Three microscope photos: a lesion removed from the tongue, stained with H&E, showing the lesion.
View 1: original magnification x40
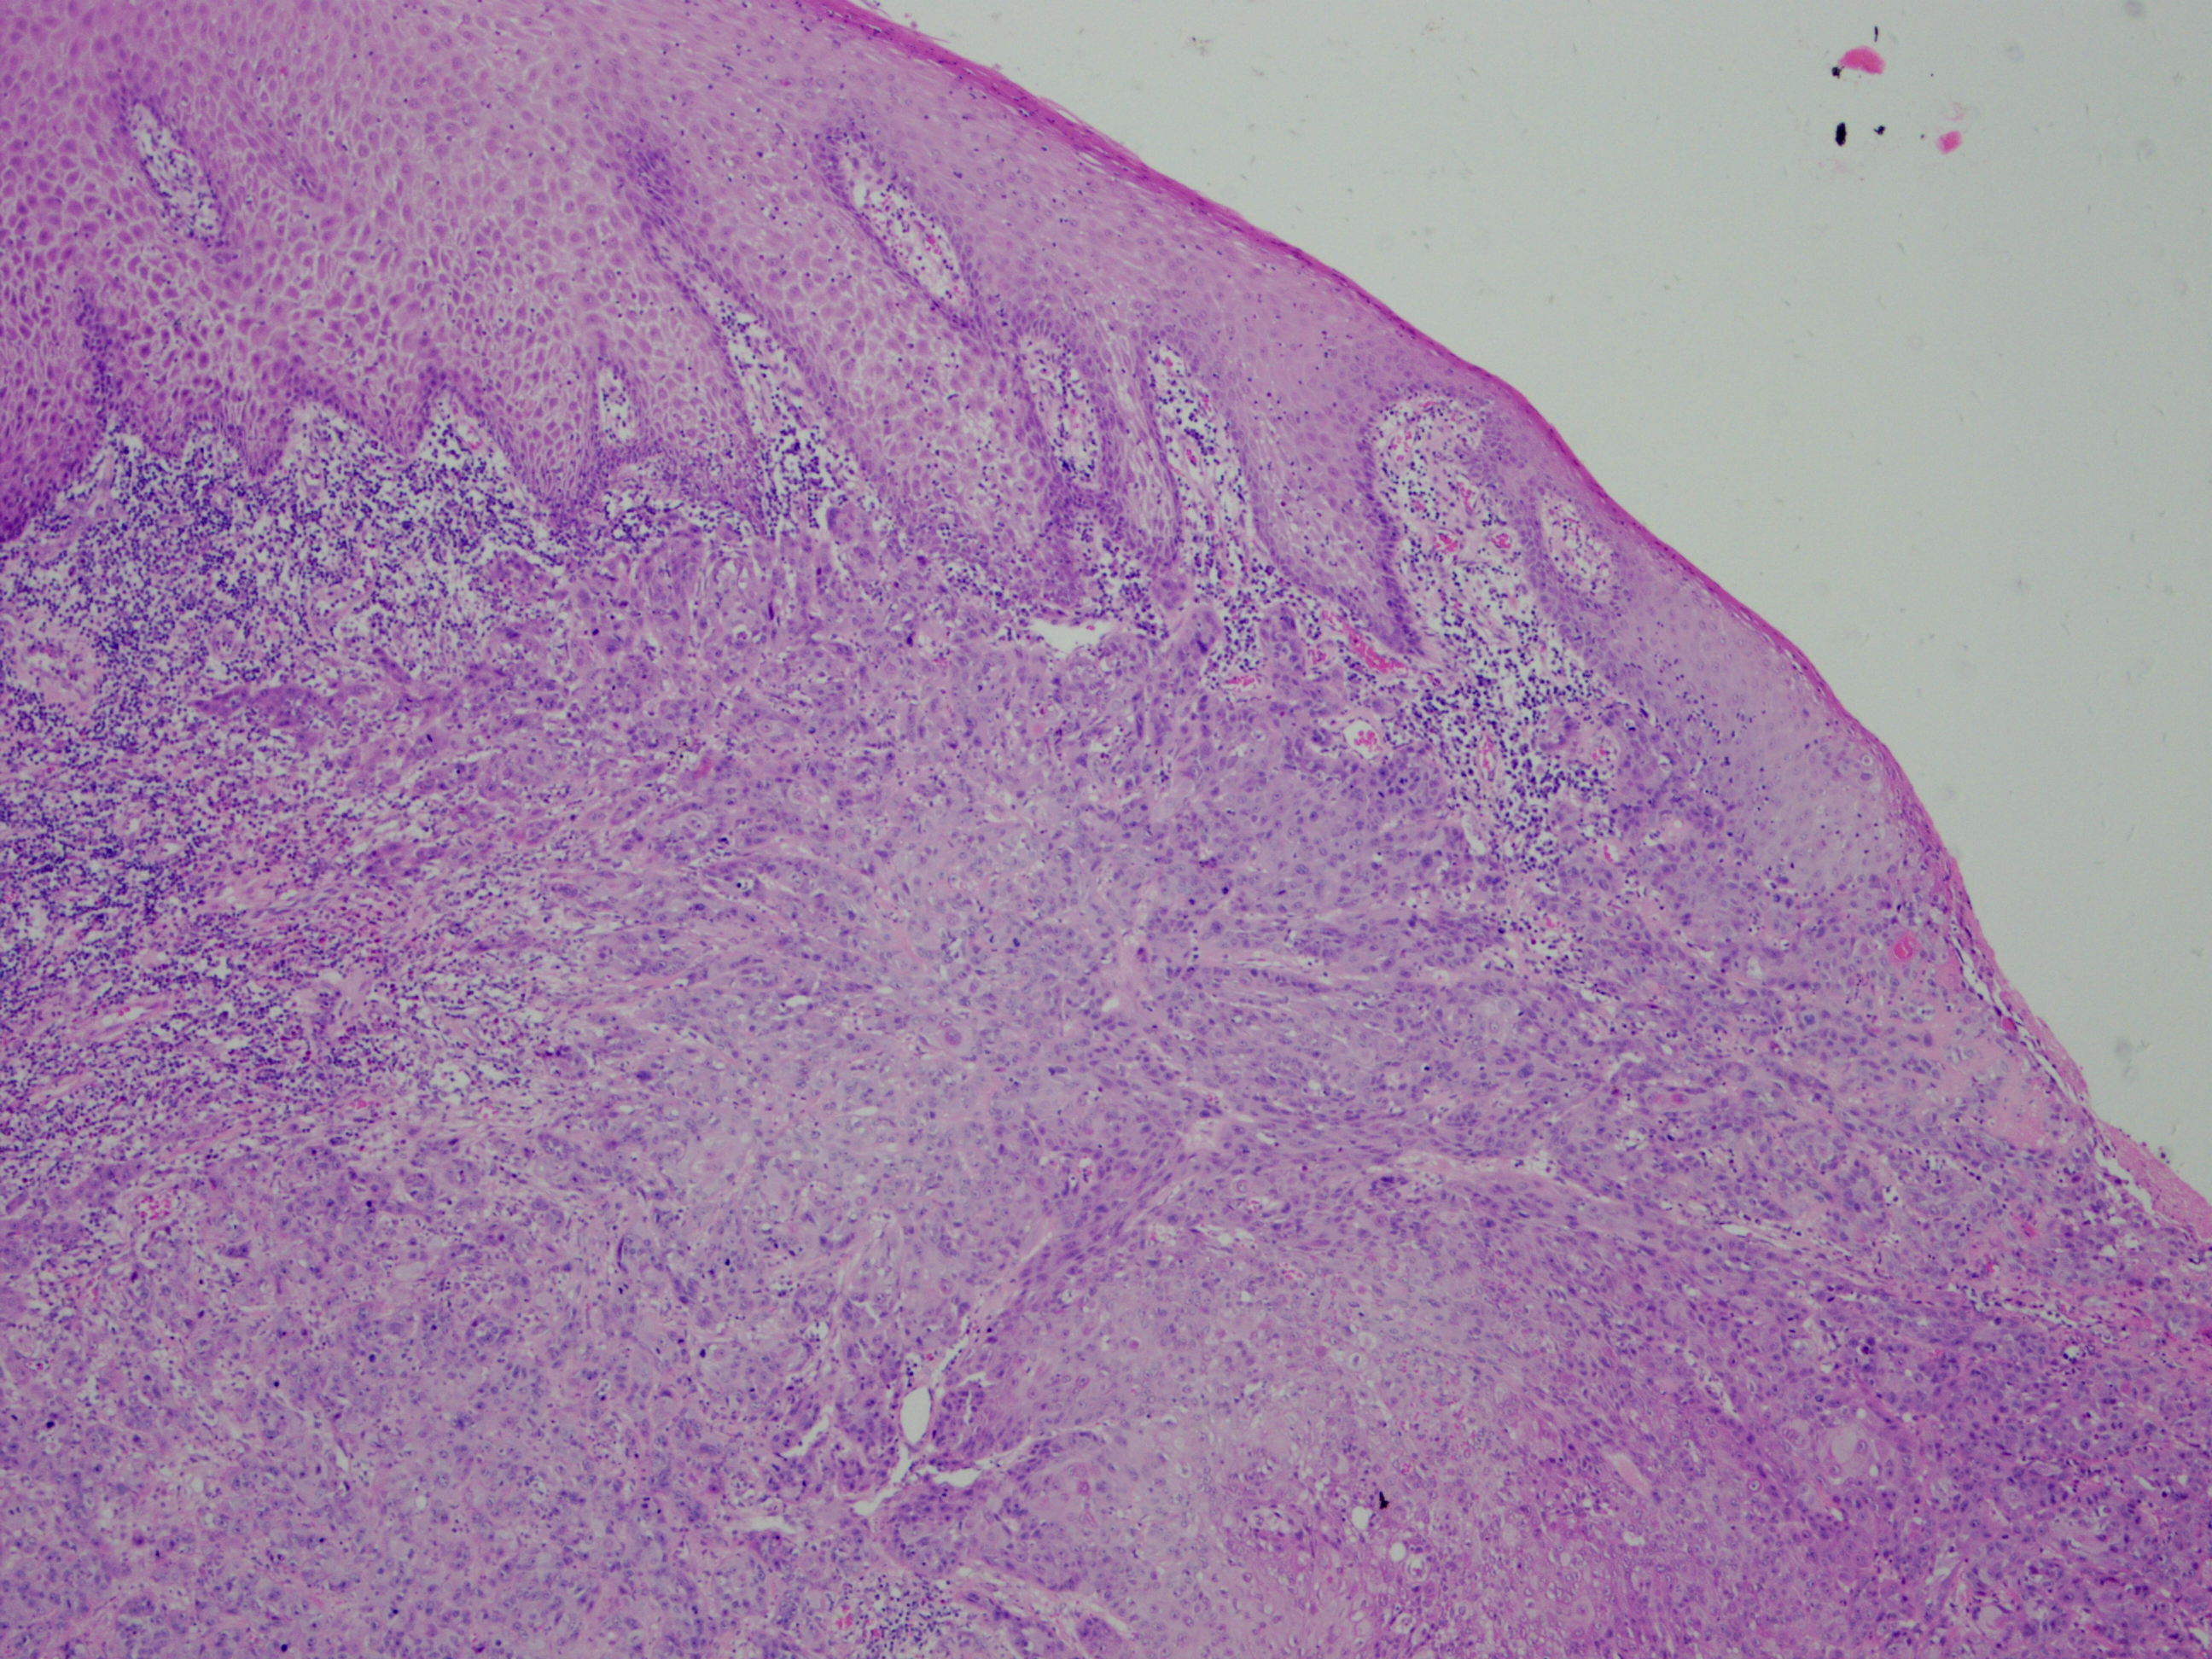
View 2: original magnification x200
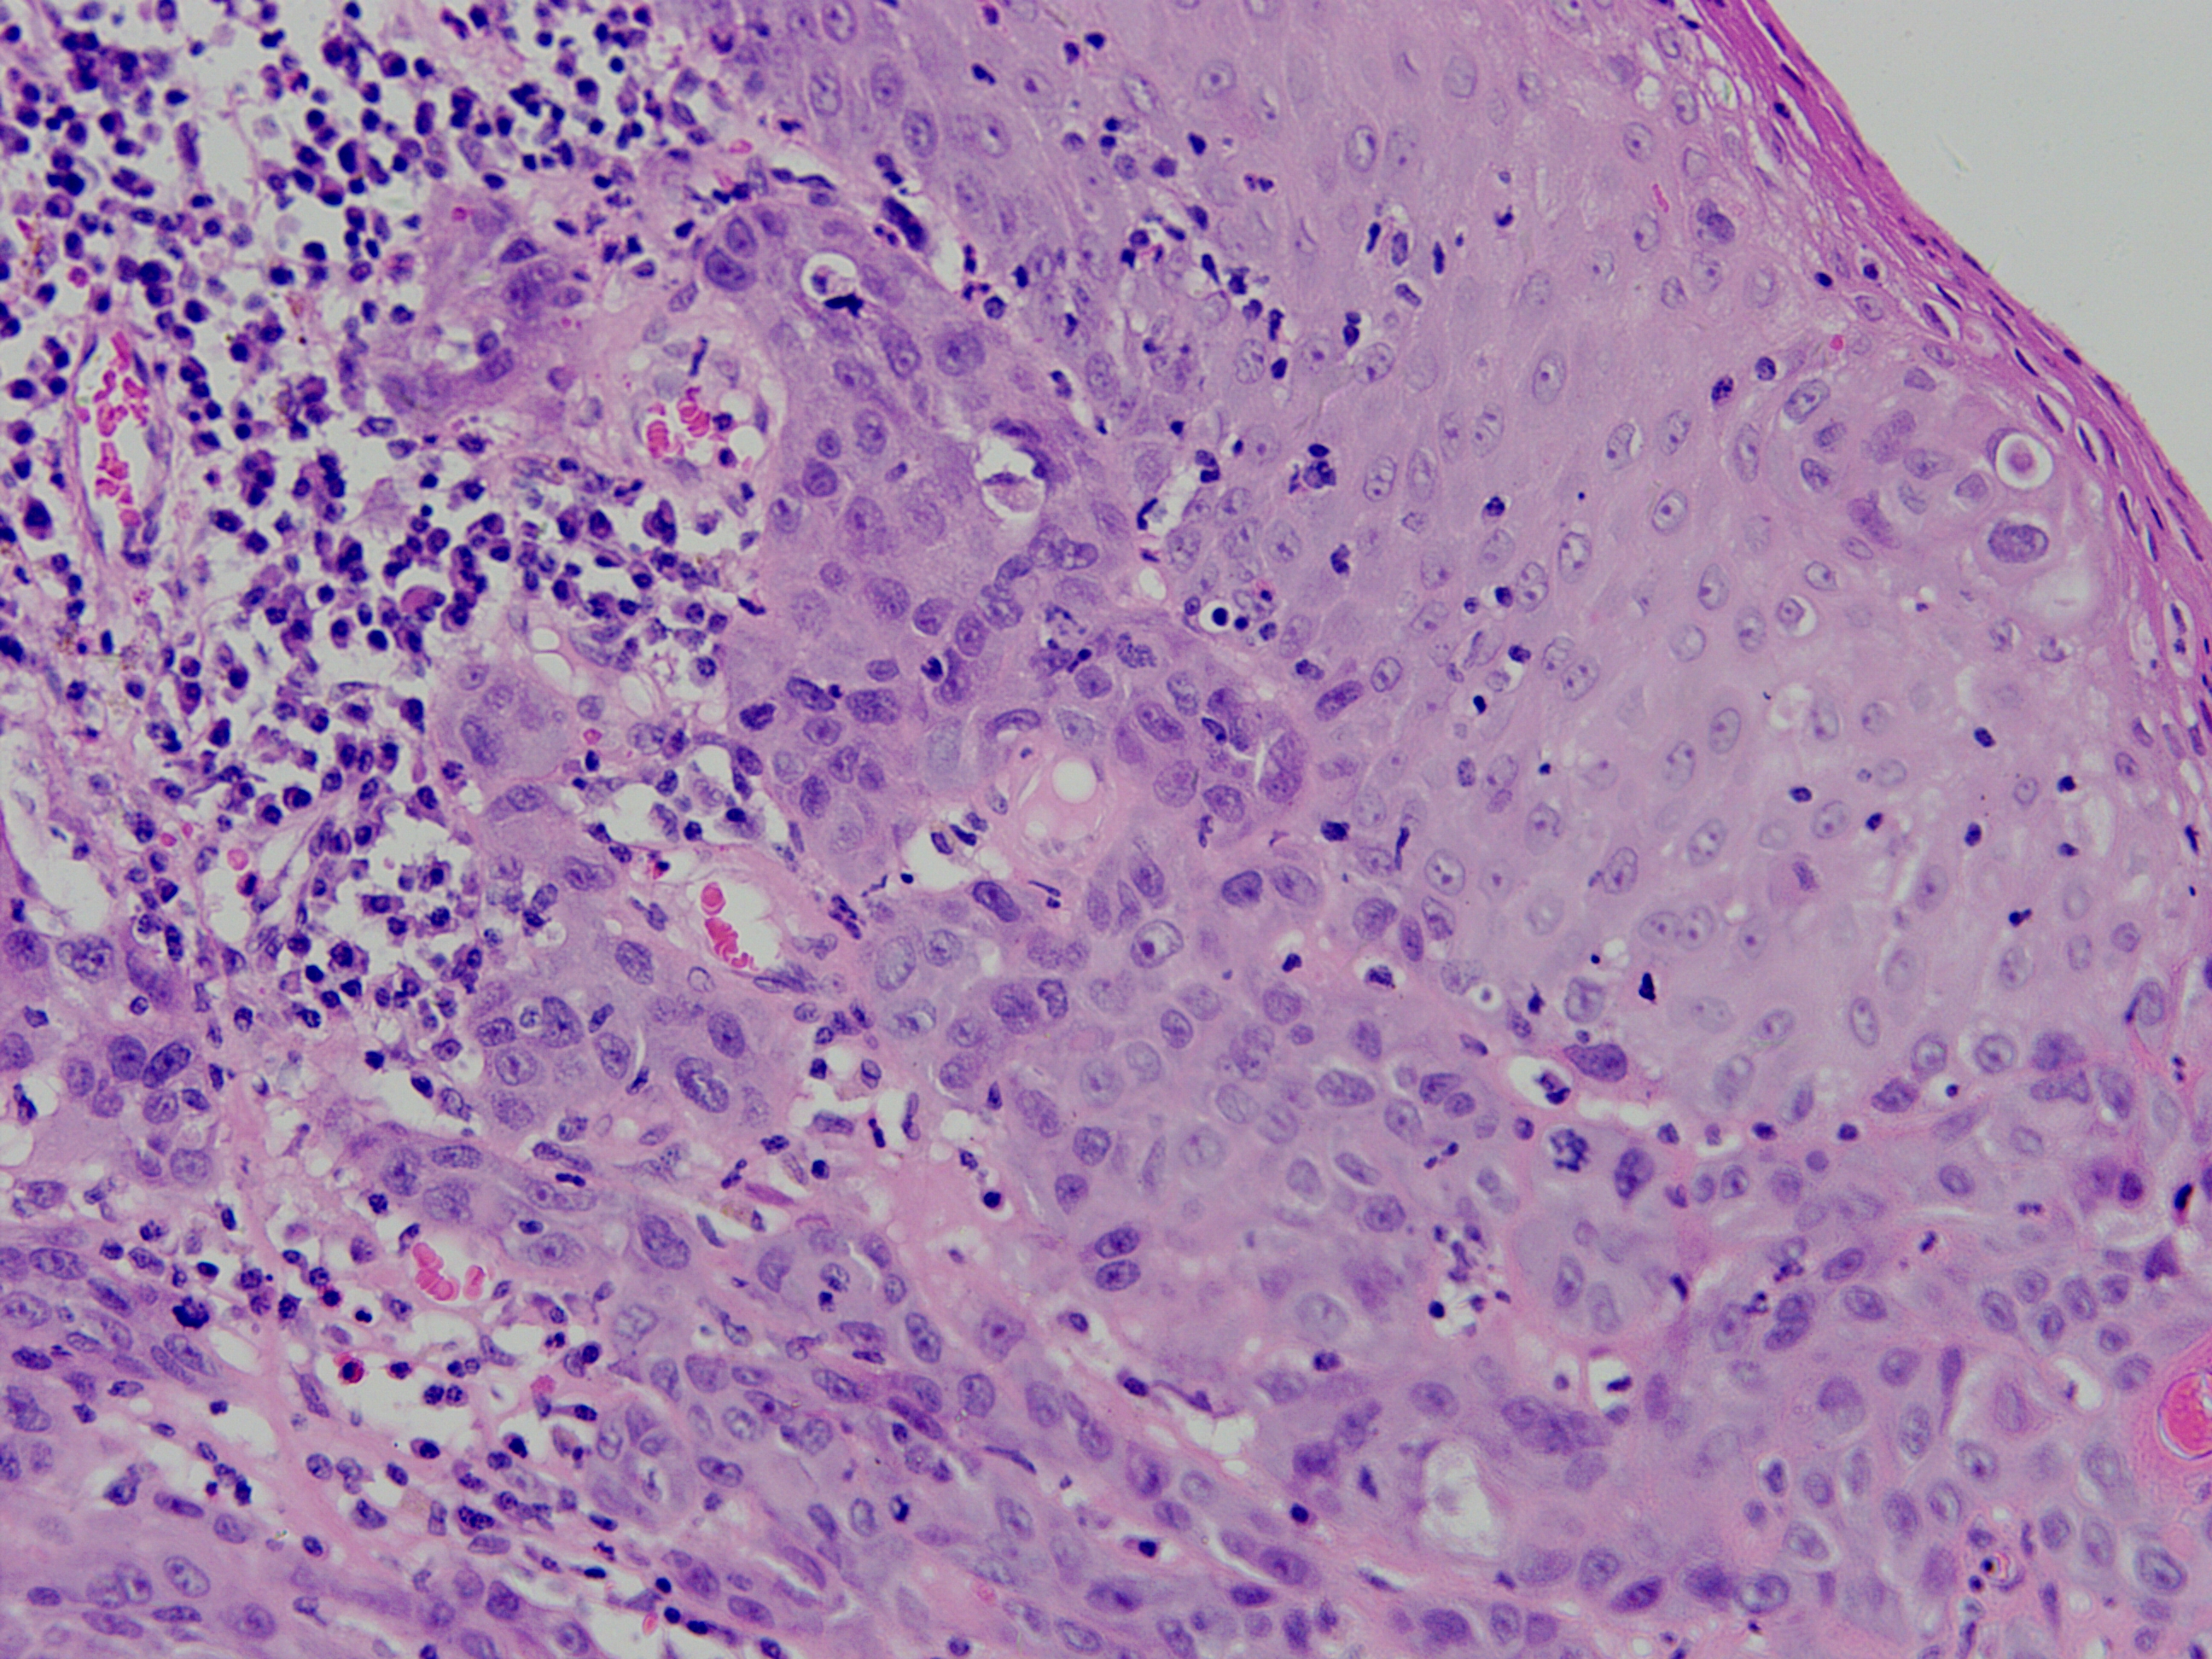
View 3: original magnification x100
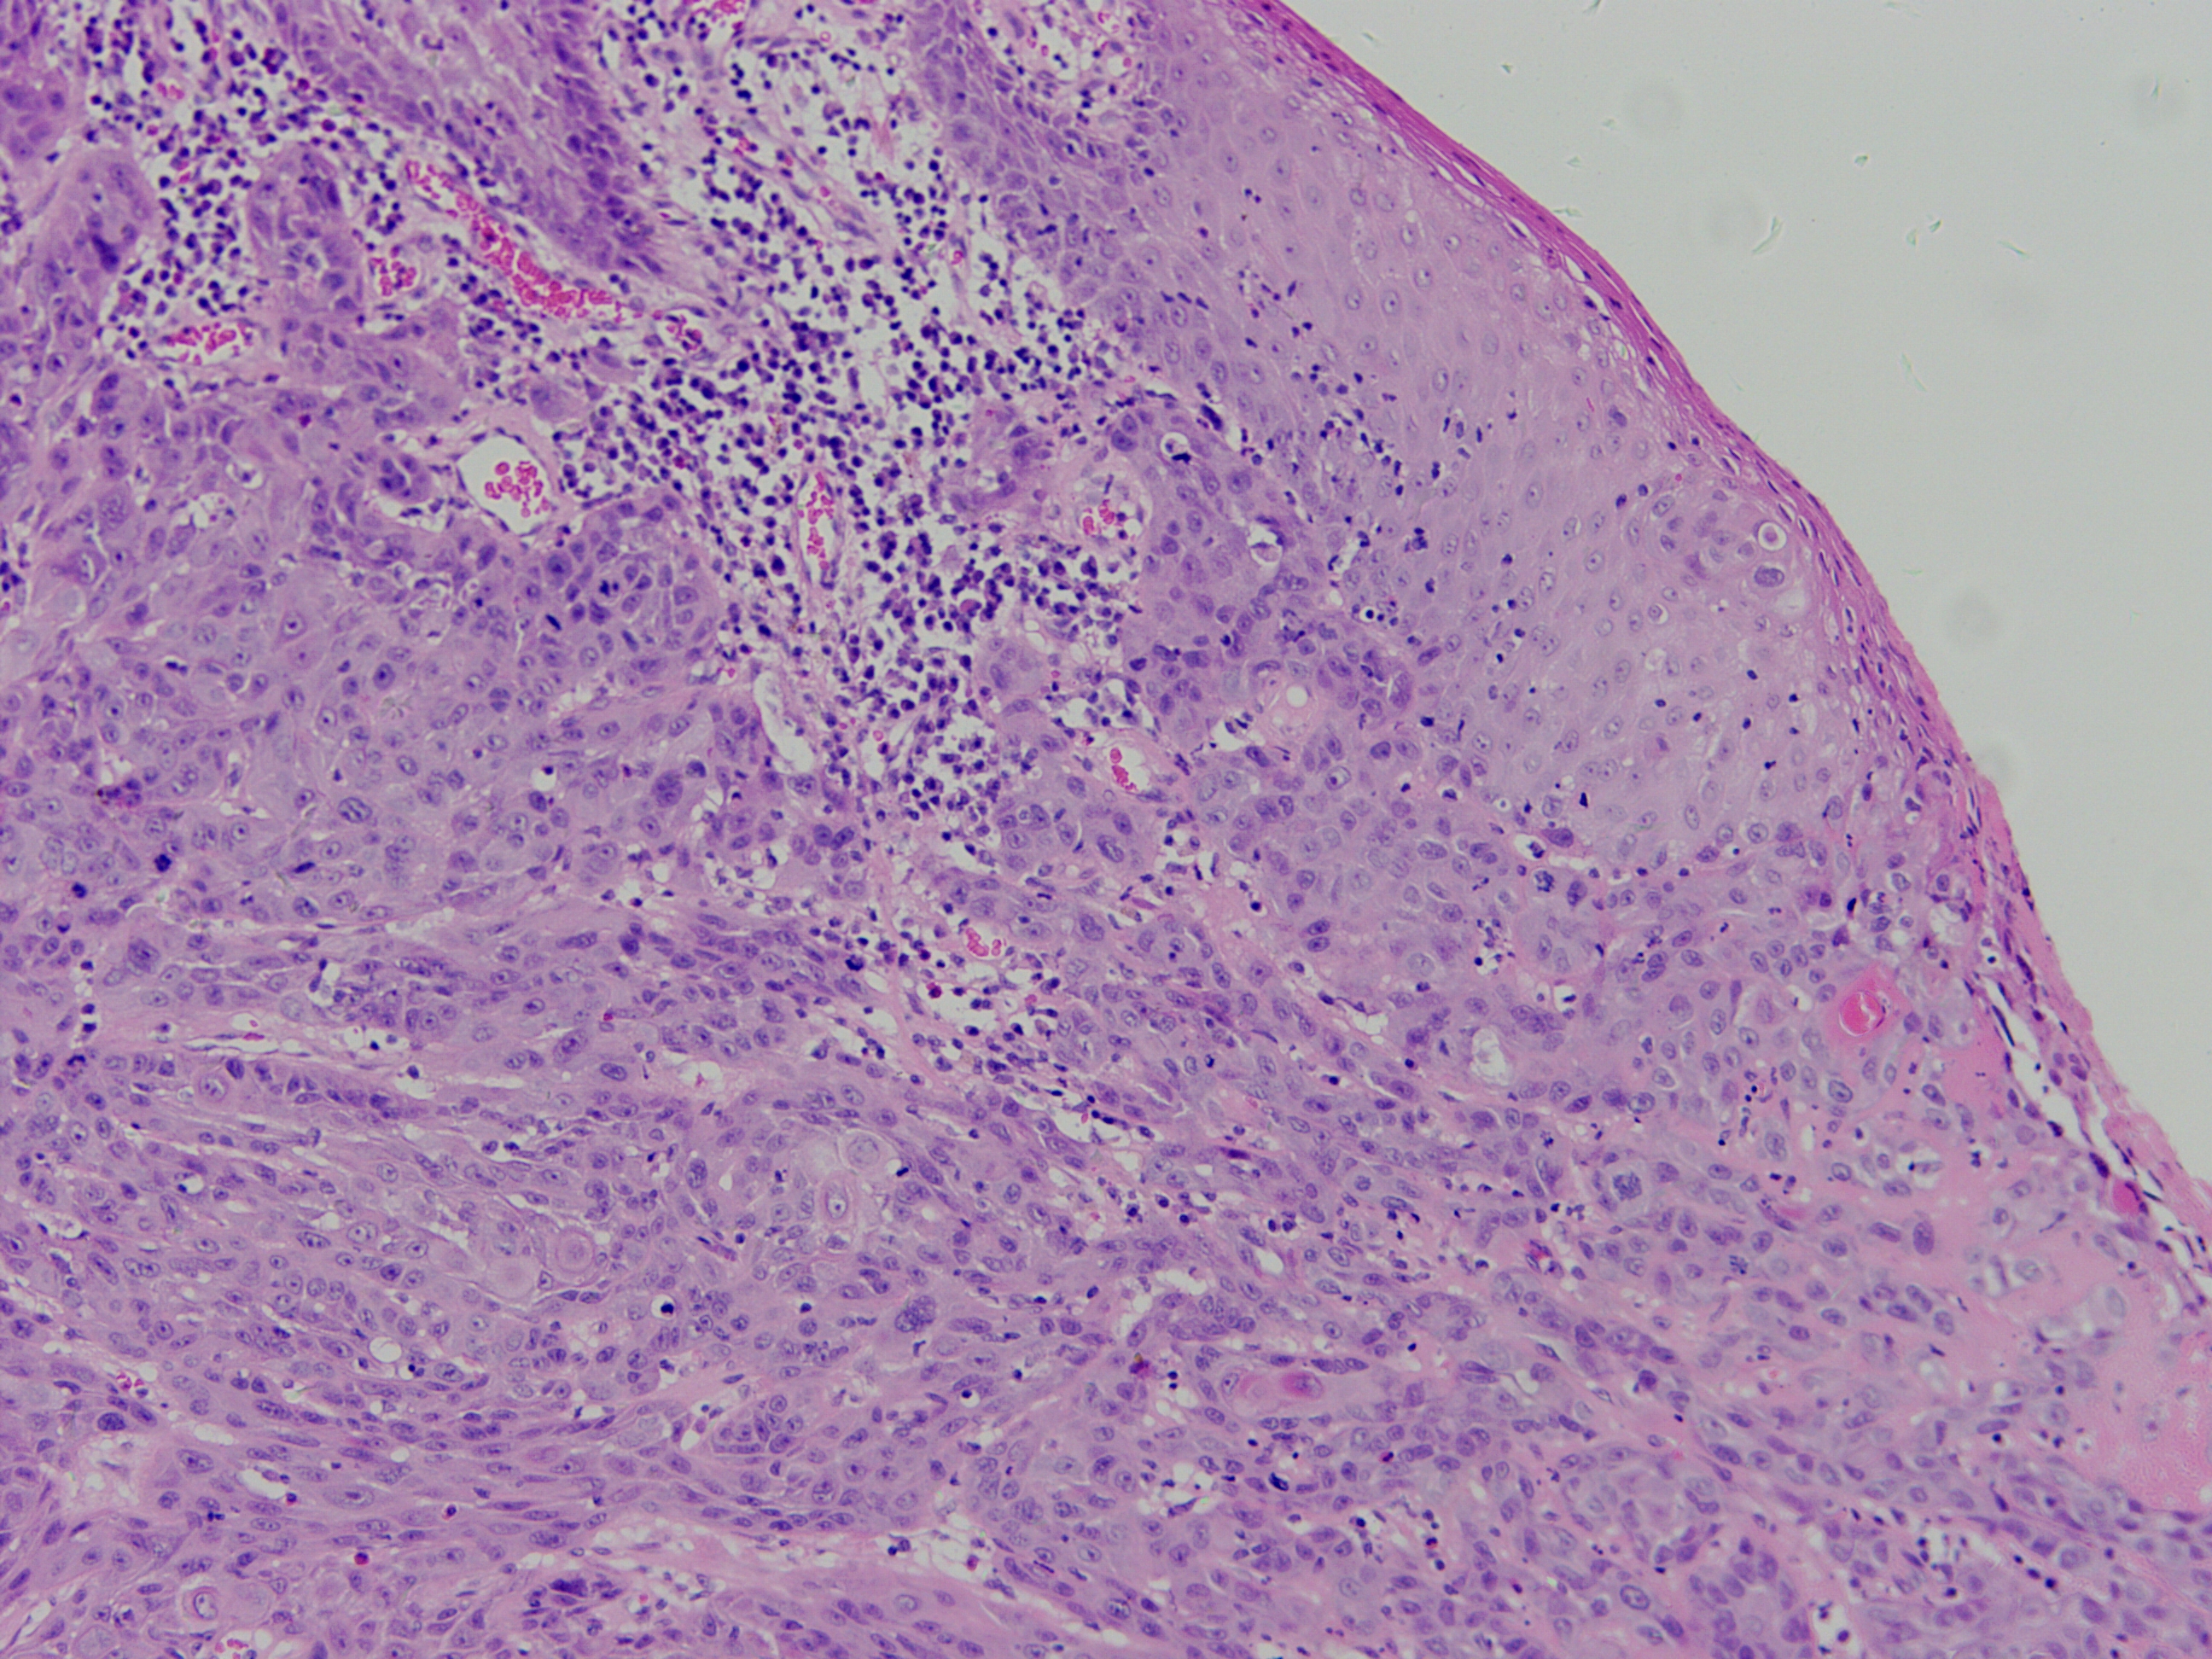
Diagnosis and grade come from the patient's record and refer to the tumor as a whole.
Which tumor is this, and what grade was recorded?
Squamous cell carcinoma (SCC), moderately differentiated.